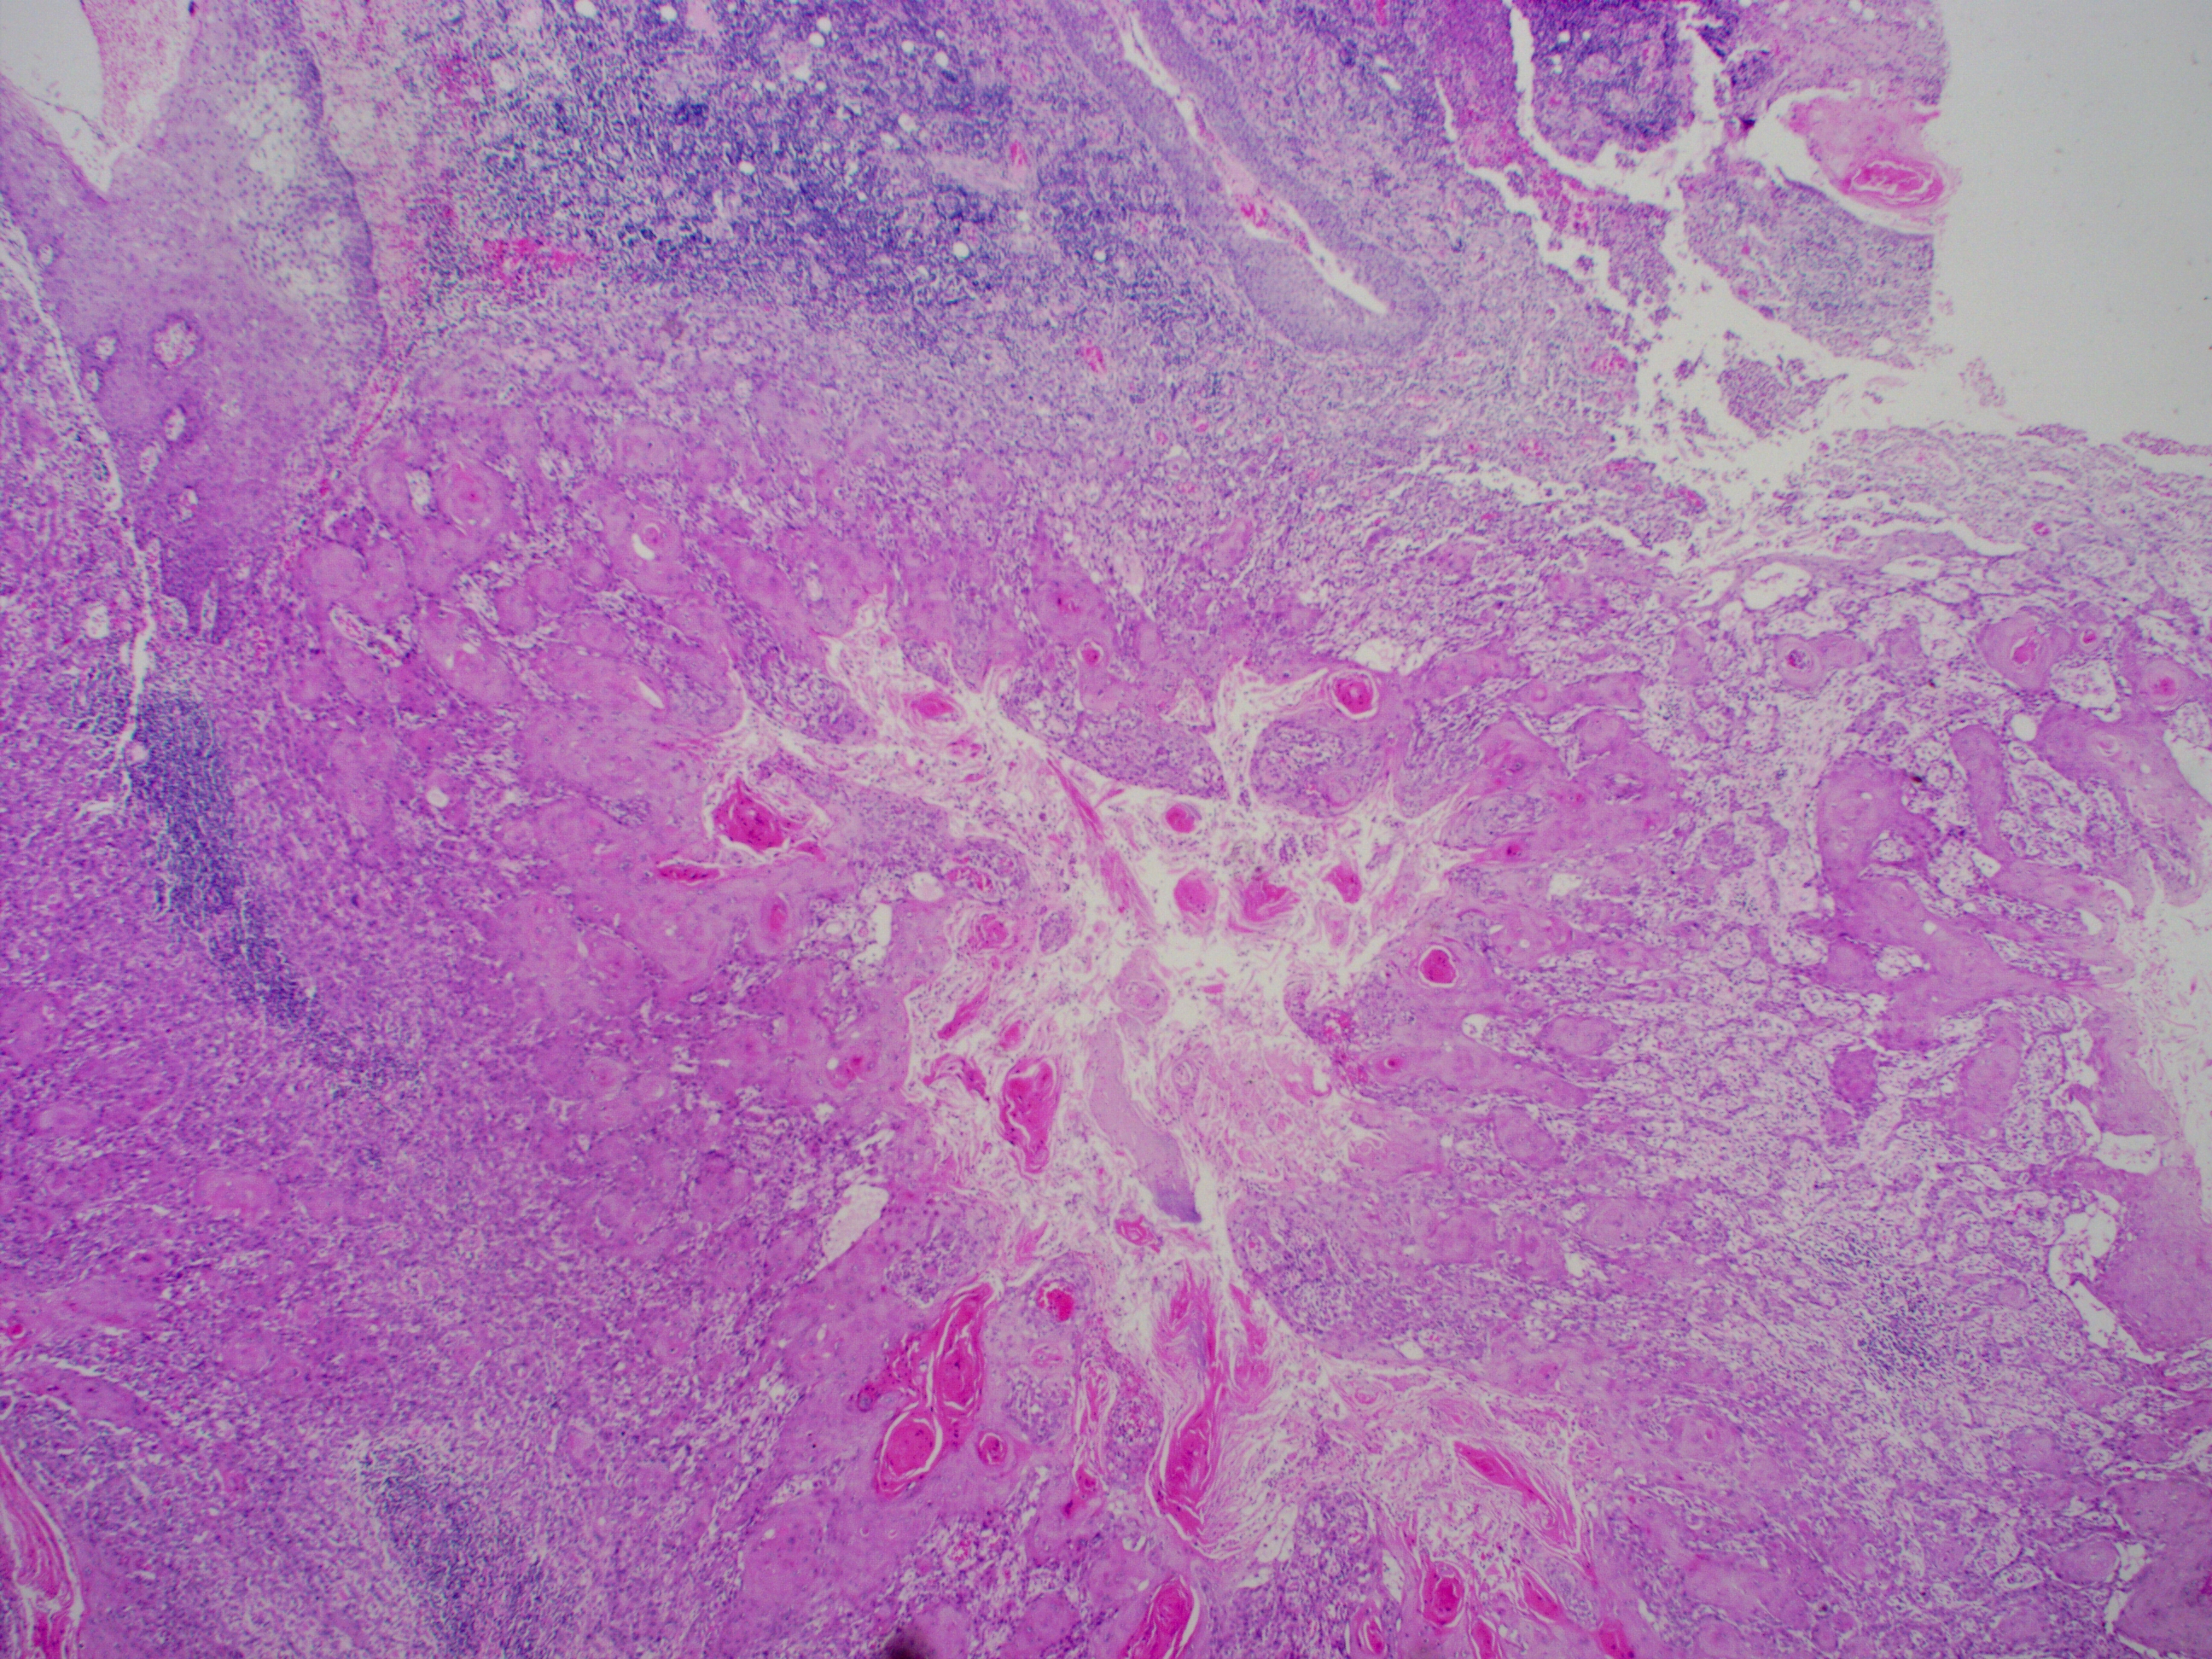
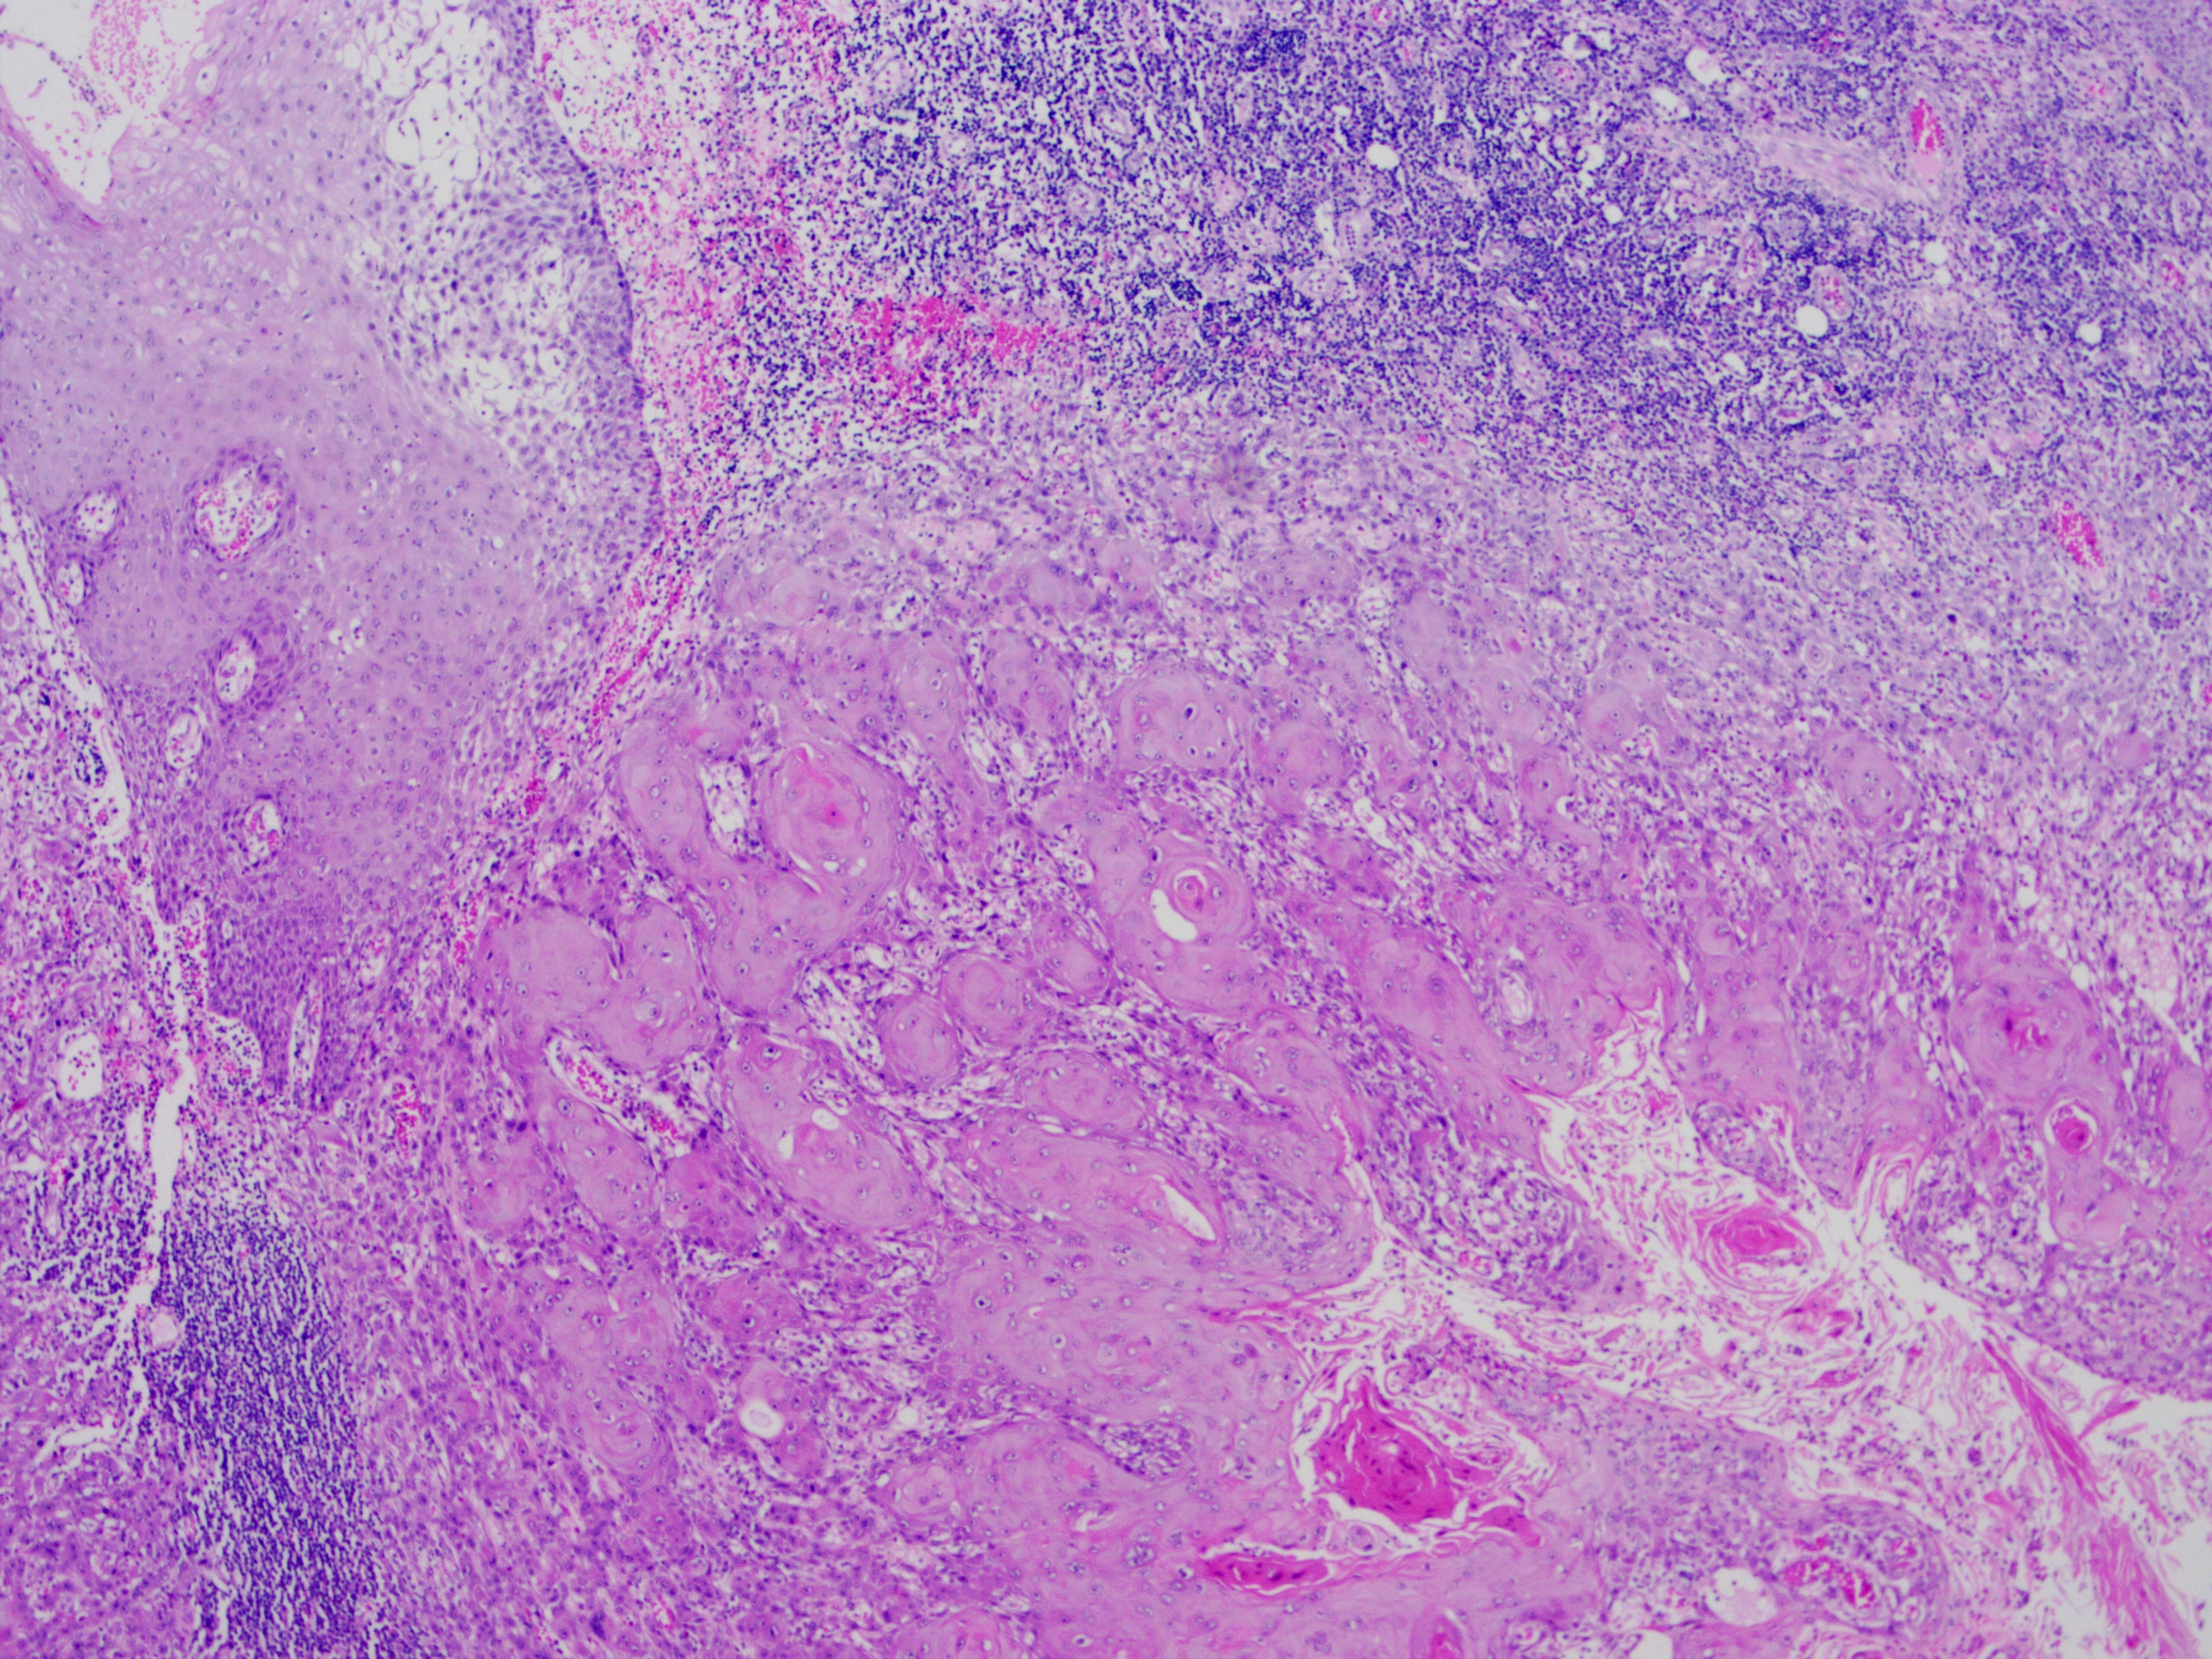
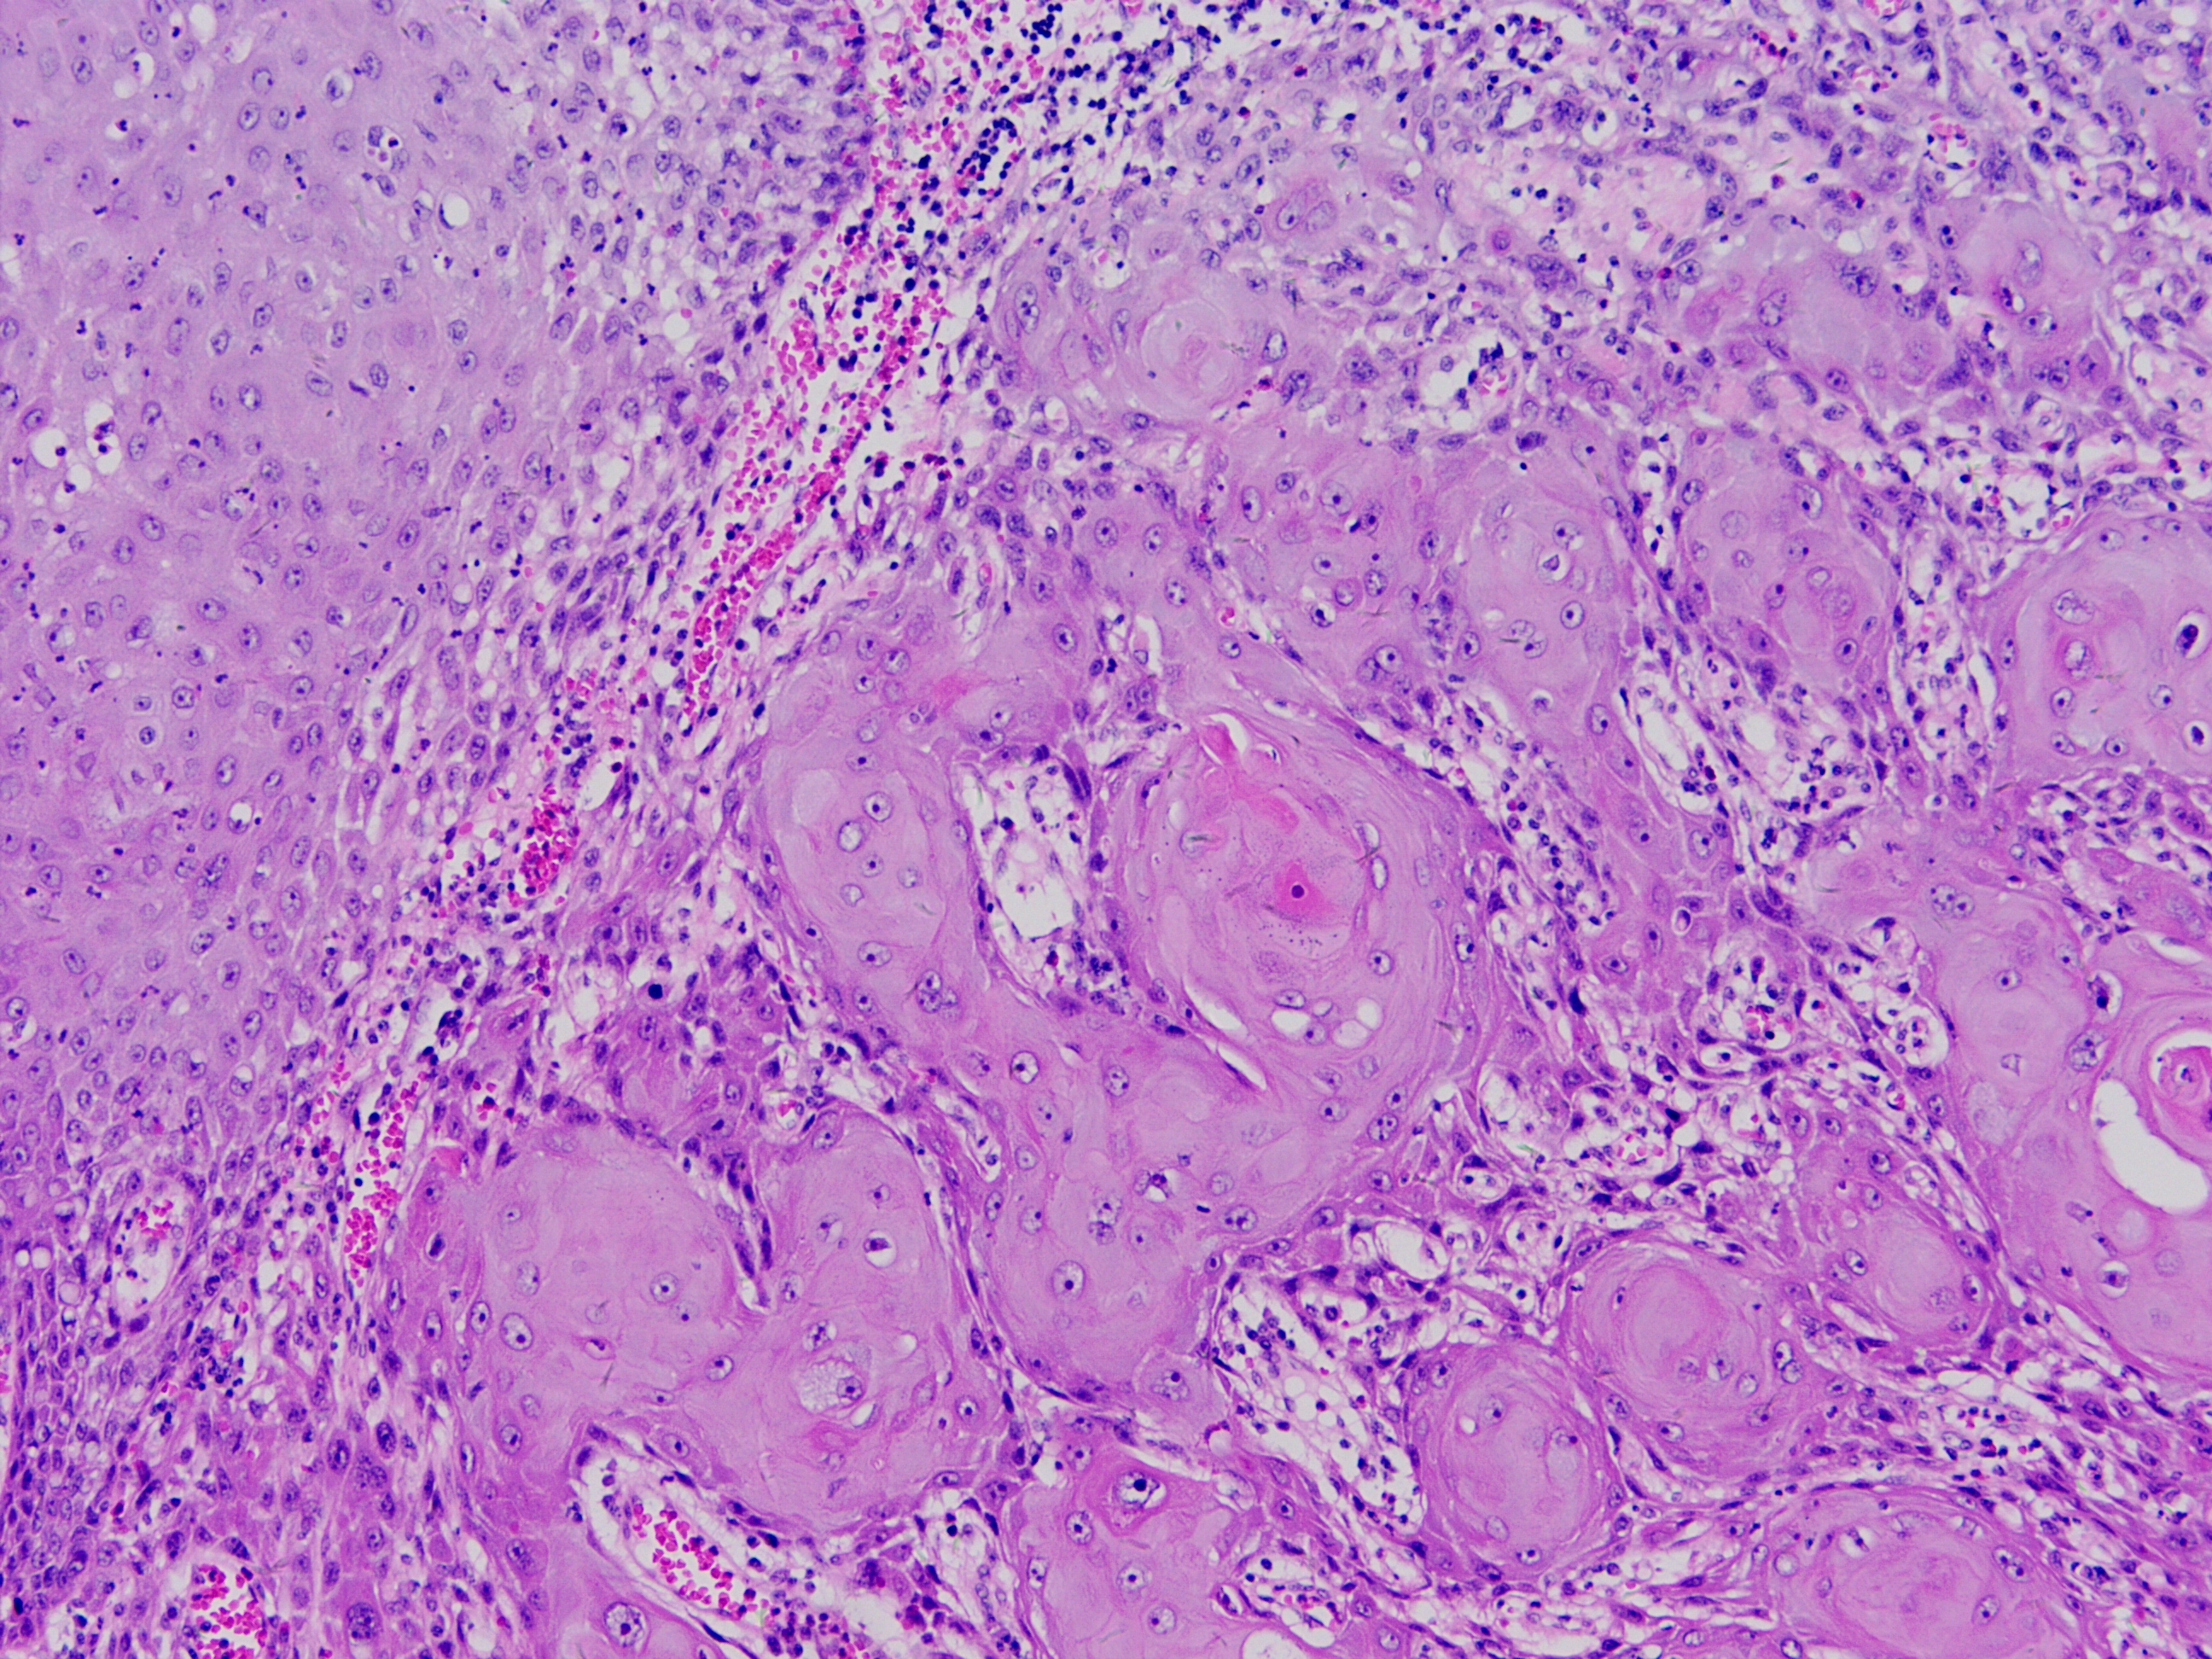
Paraffin section from the tongue, H&E: three microscope photos from the tumor at original magnifications of x20, x40 and x100, in that order.
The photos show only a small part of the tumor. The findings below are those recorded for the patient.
Diagnosis: squamous cell carcinoma
Histologic grade: well differentiated
Perineural invasion: none recorded
Intravascular tumor emboli: none recorded
Metastasis to head and neck lymph nodes: yes
Resection margin: clear of tumor